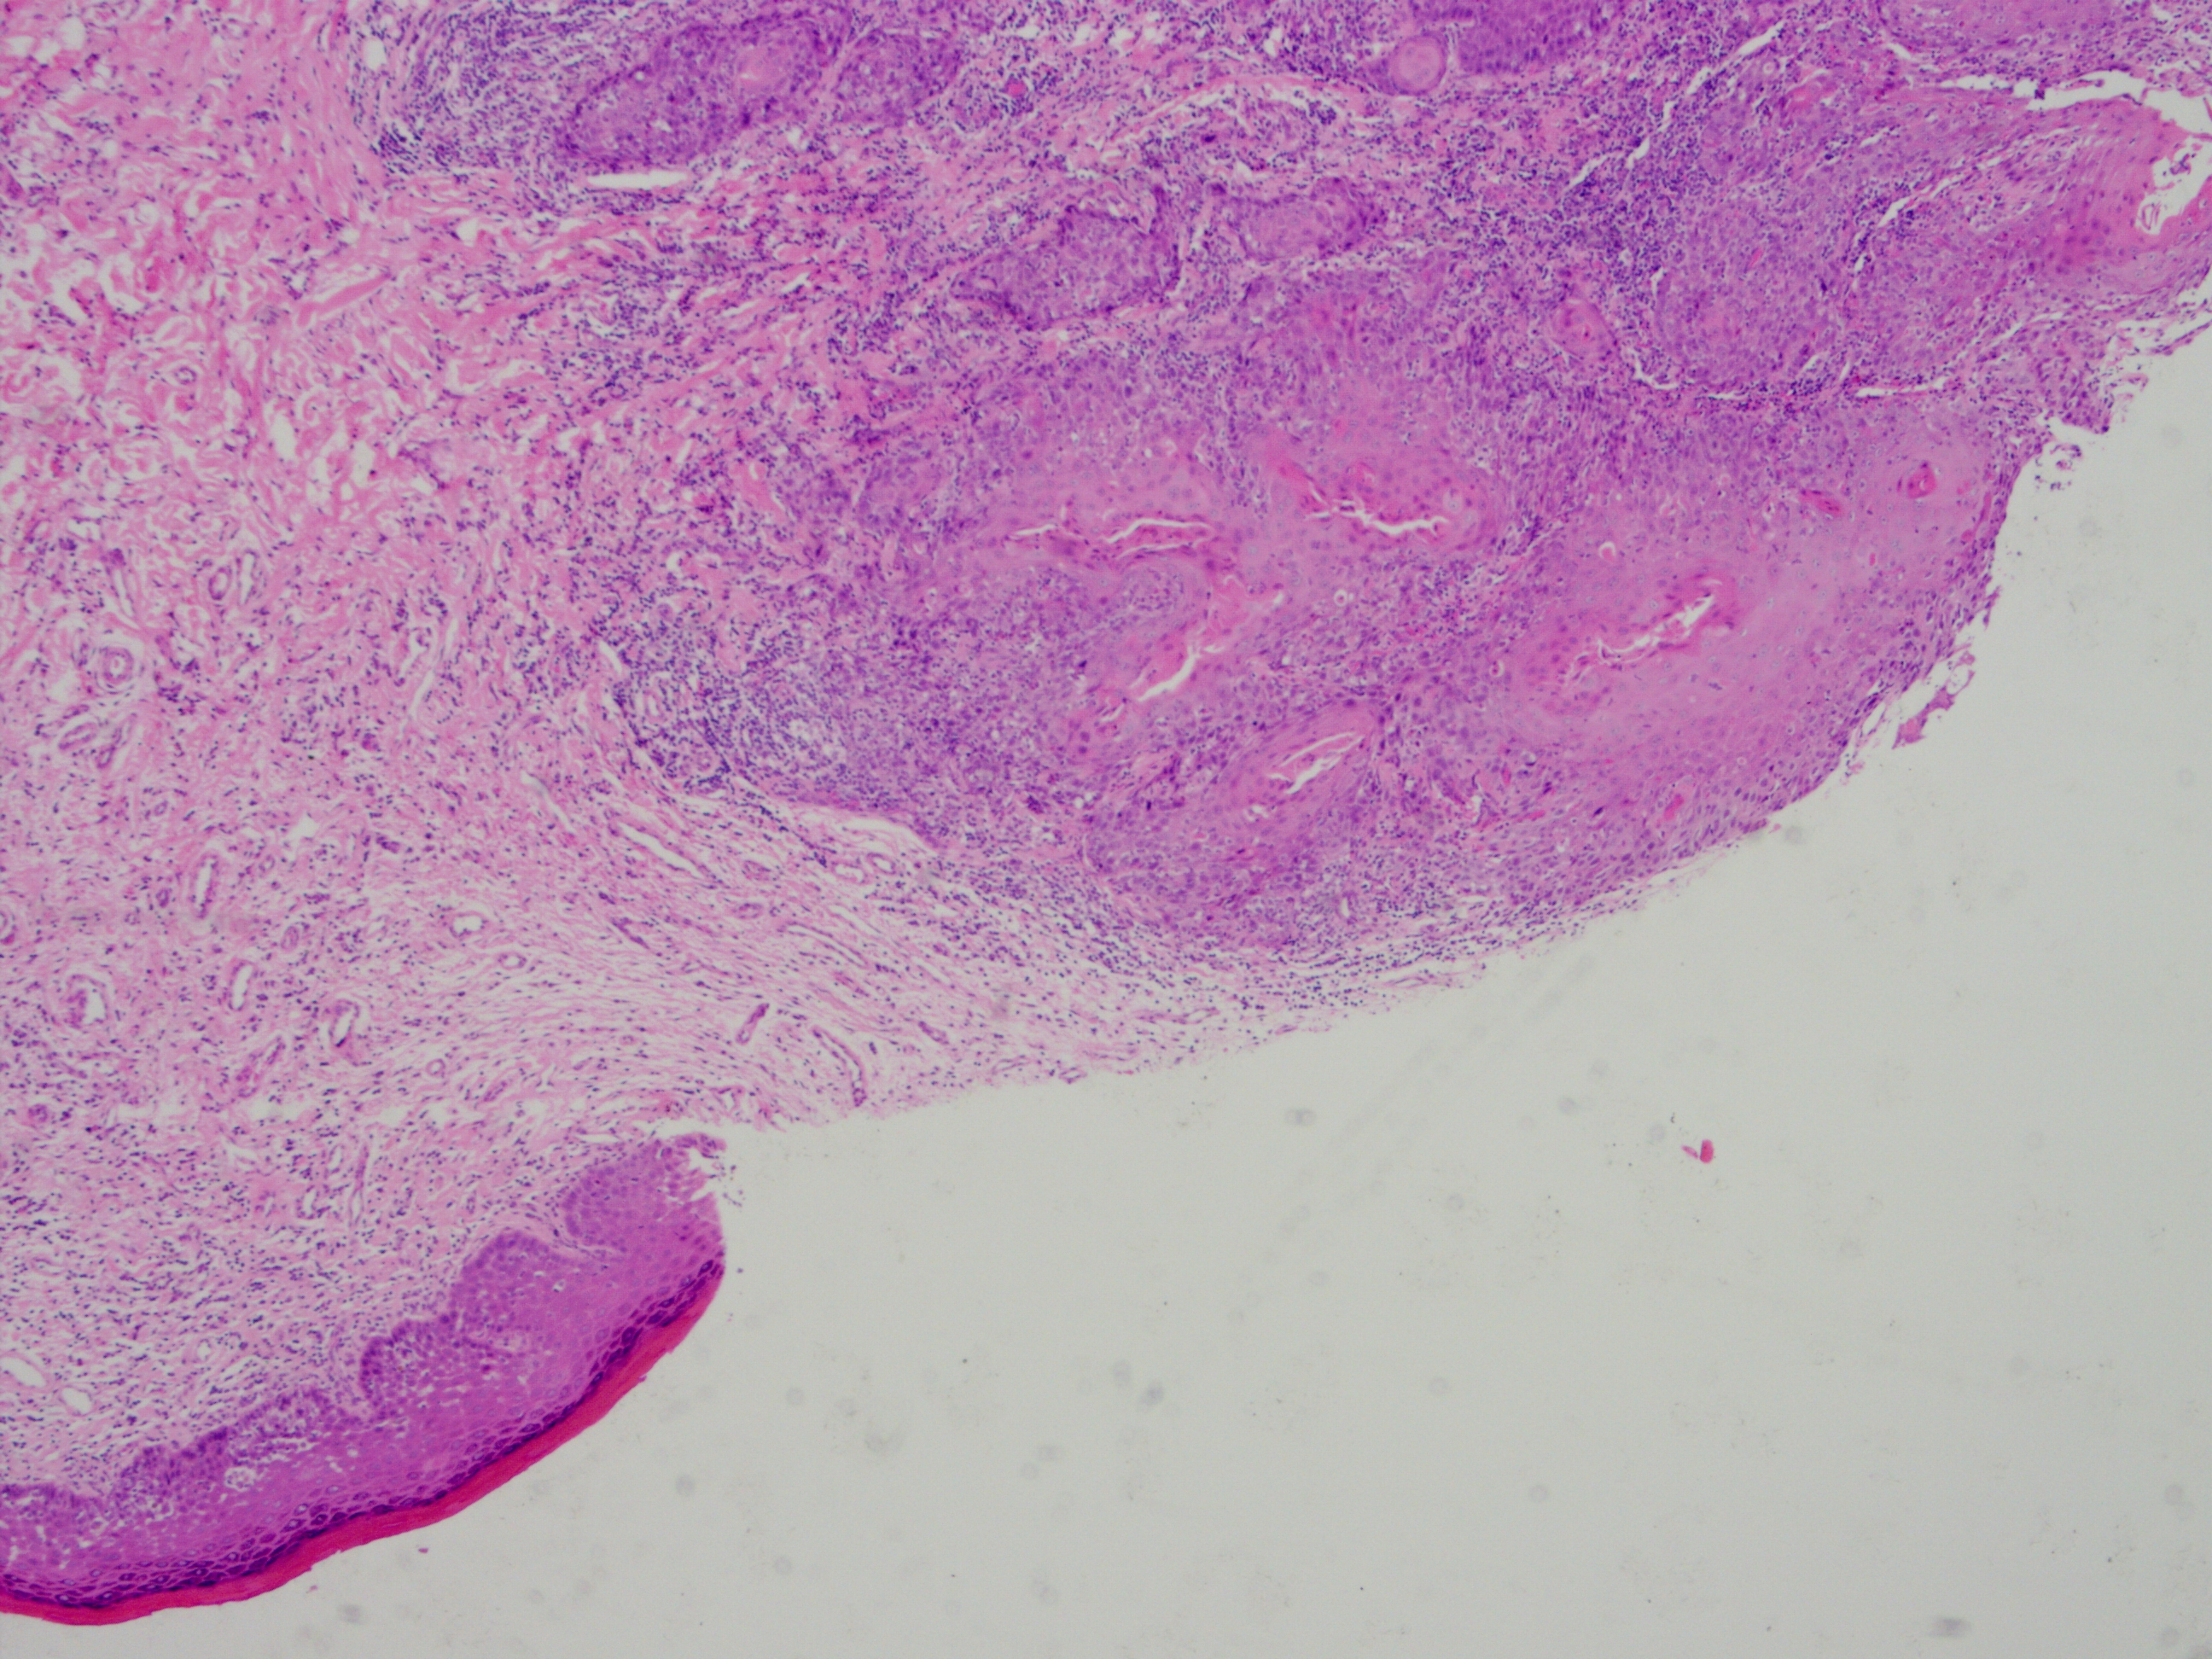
(H&E, 4× objective)
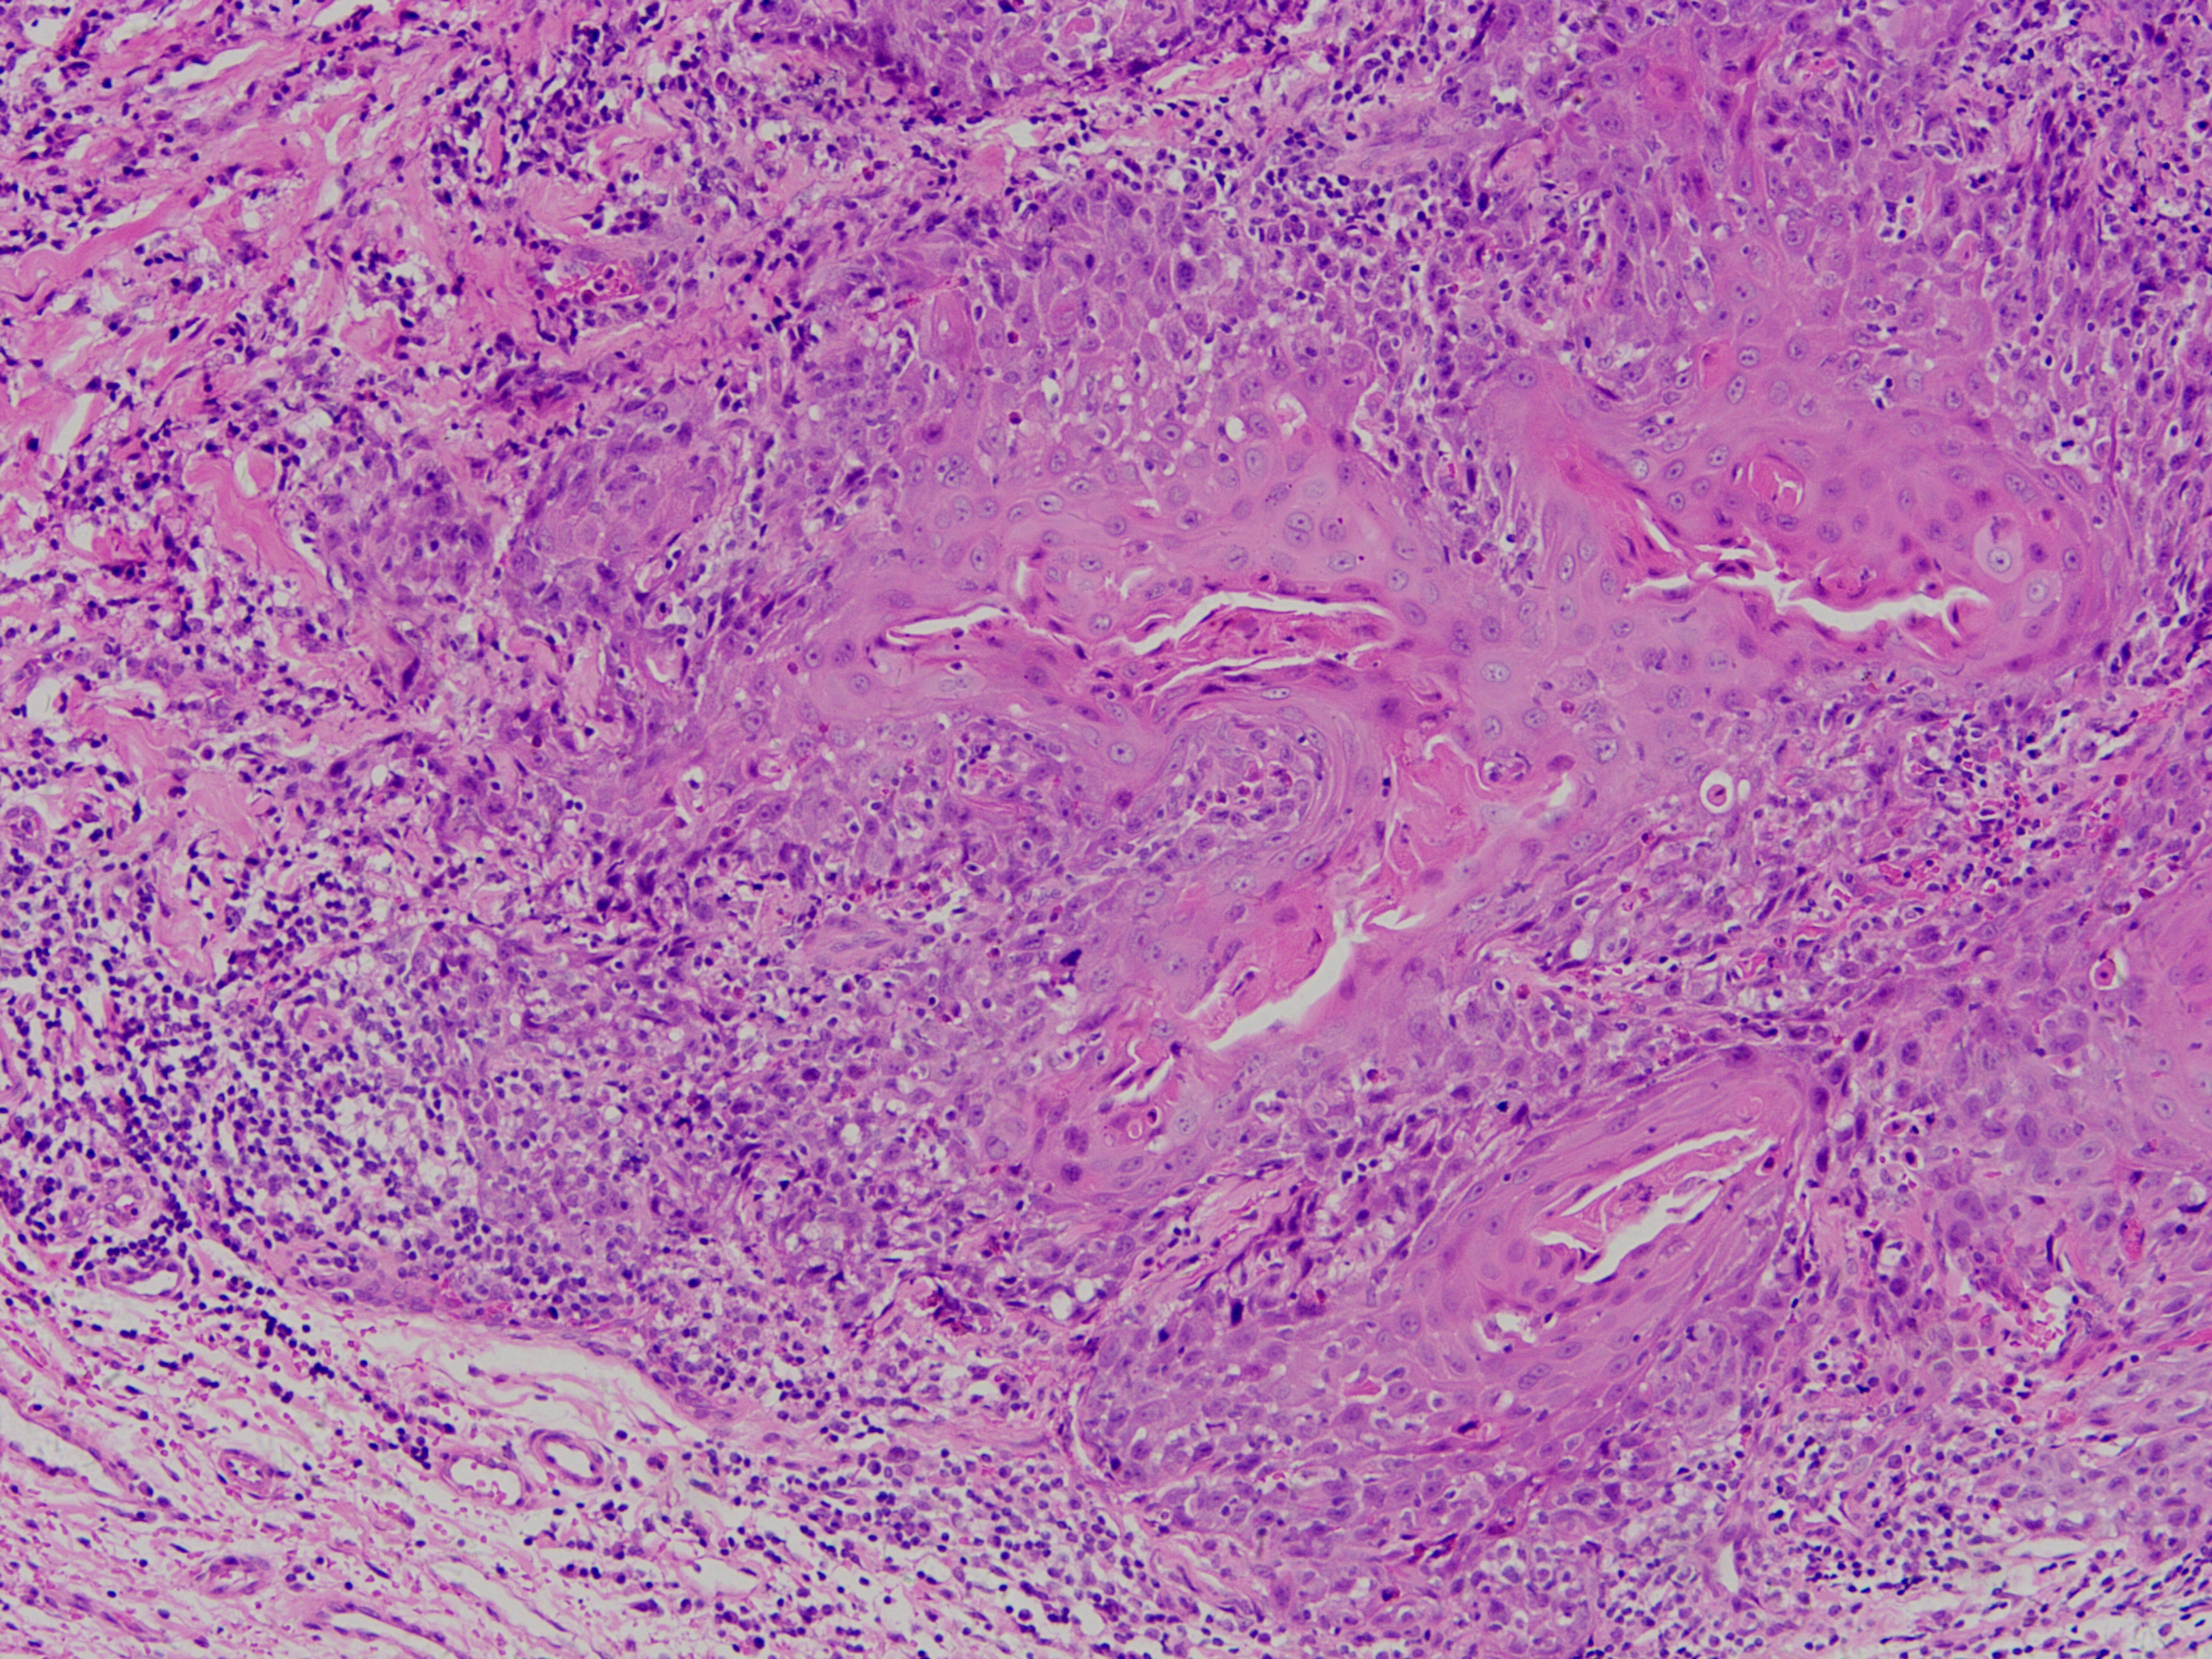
(H&E, 10× objective)
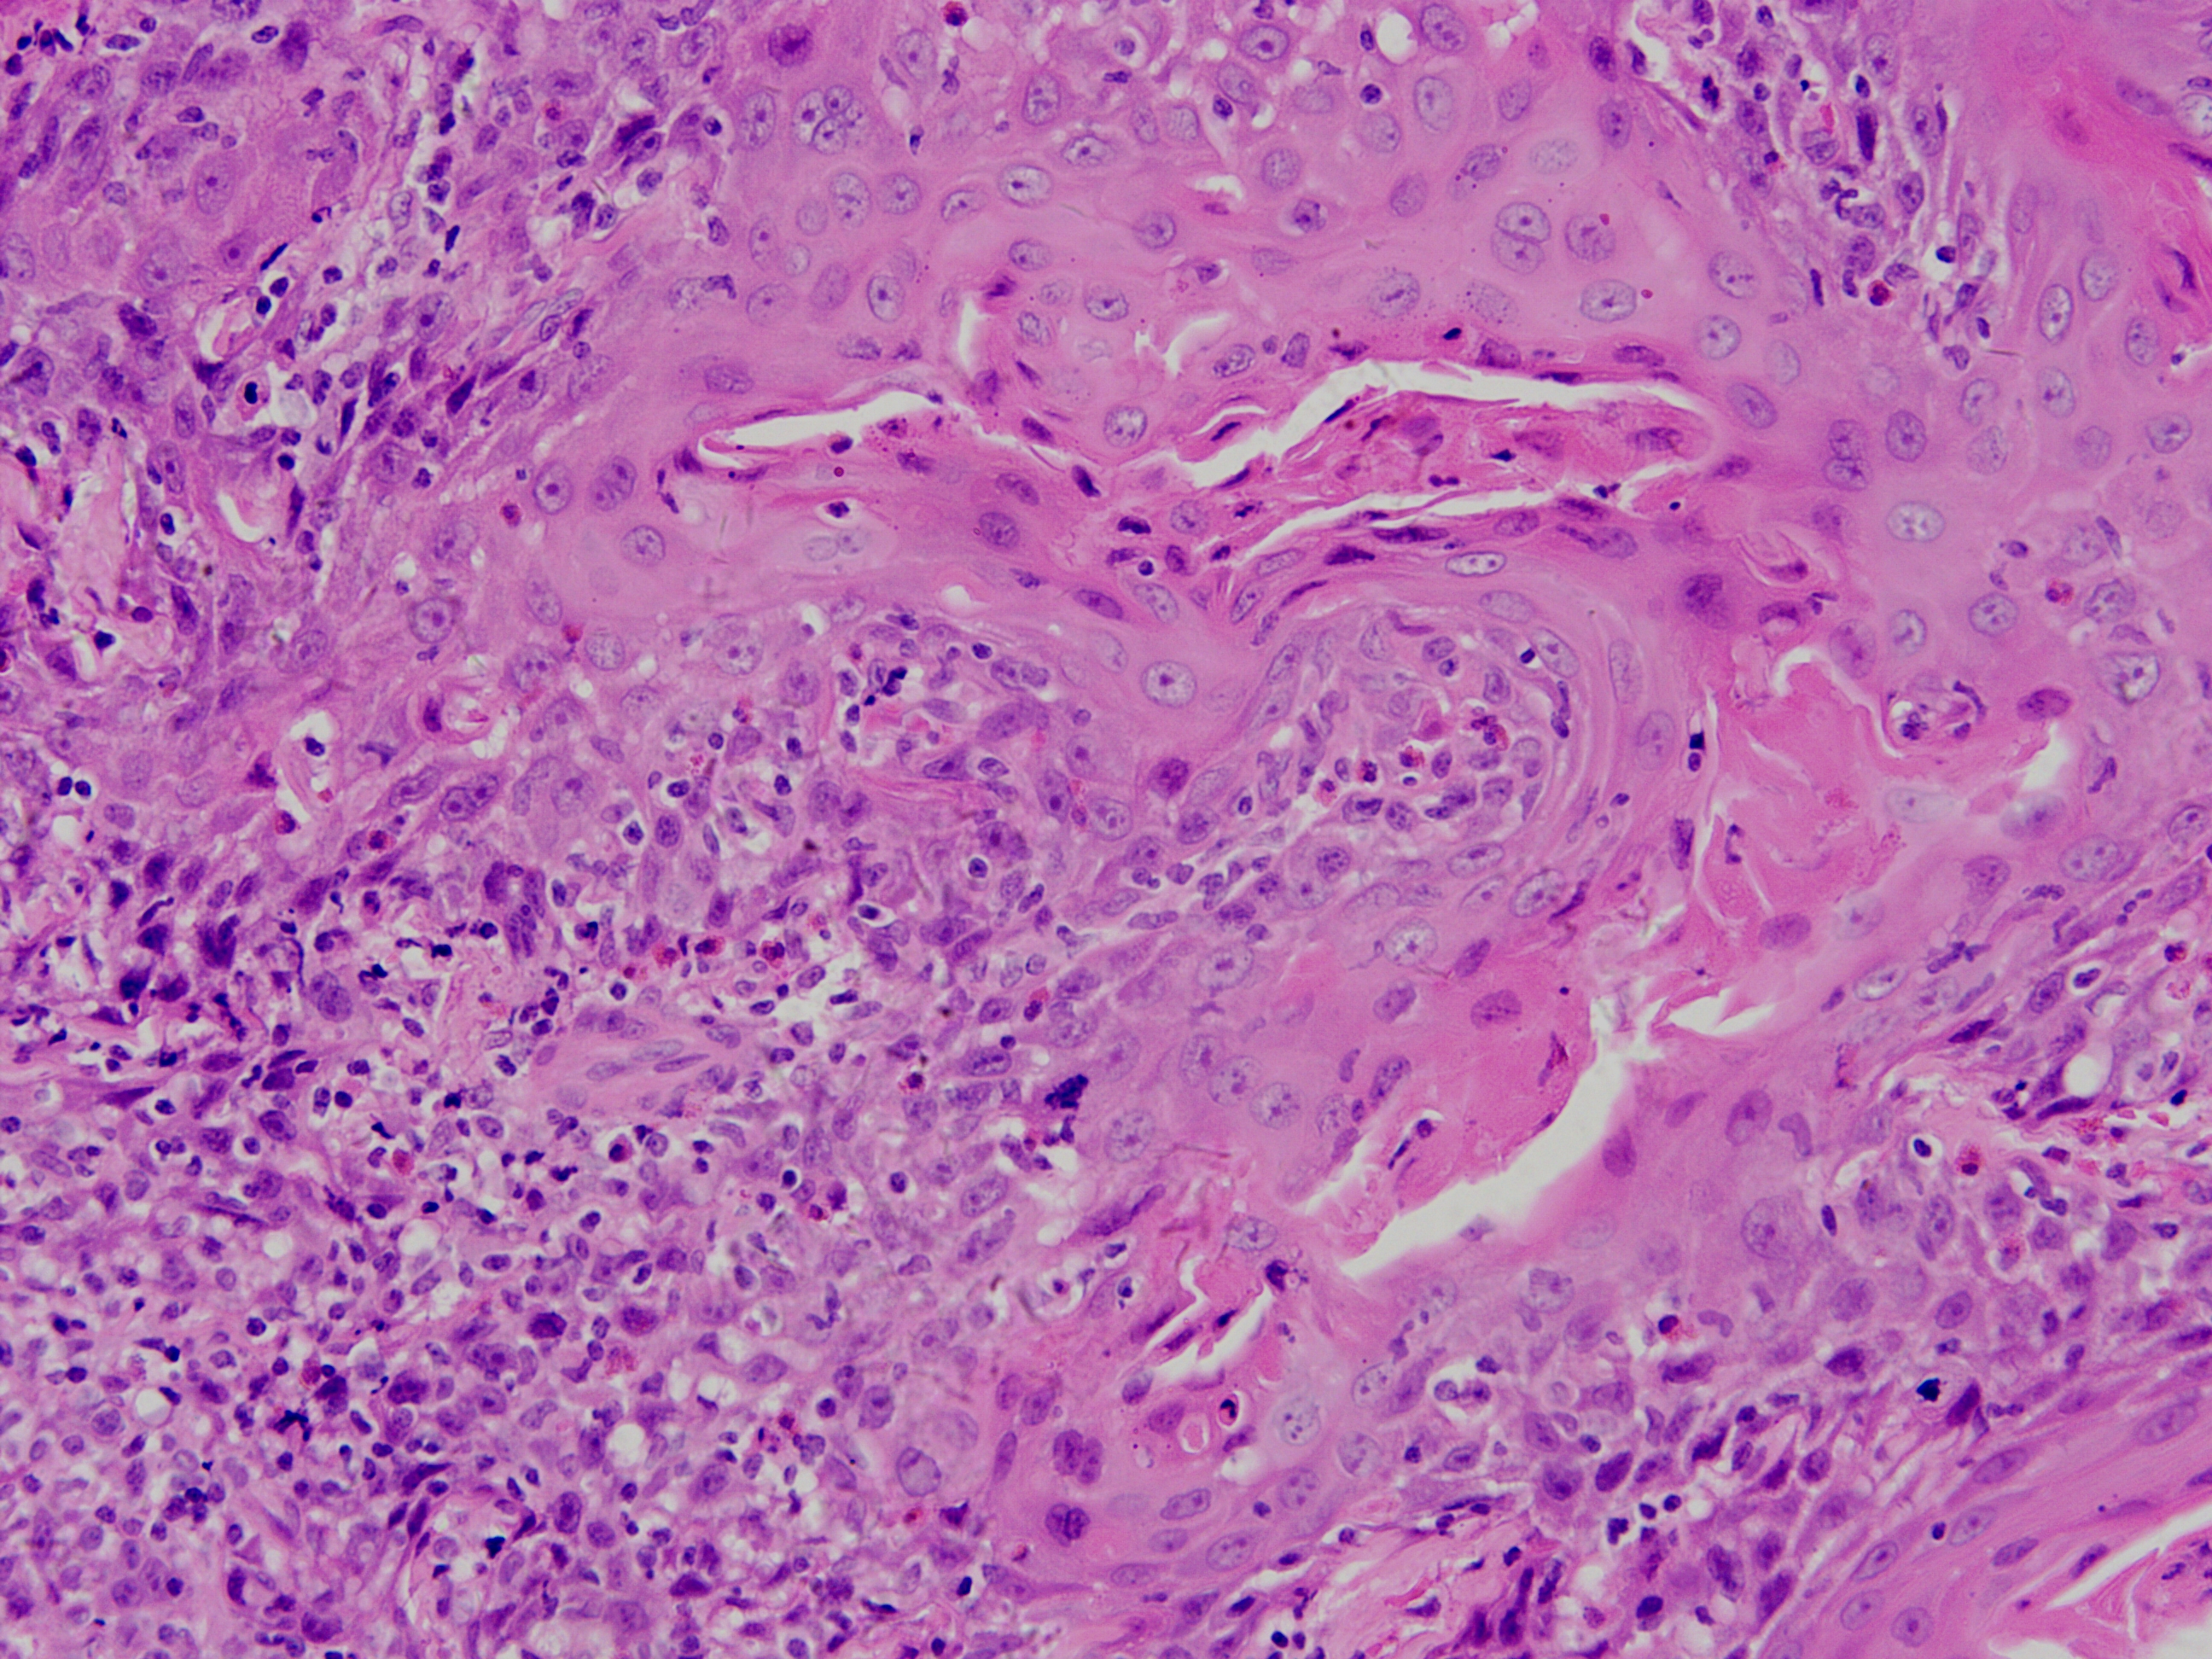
(H&E, 20× objective)
H&E section from the oropharynx or palate showing the tumor.
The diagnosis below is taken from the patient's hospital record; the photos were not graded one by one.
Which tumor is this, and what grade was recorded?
Moderately differentiated squamous cell carcinoma of the oropharynx or palate.